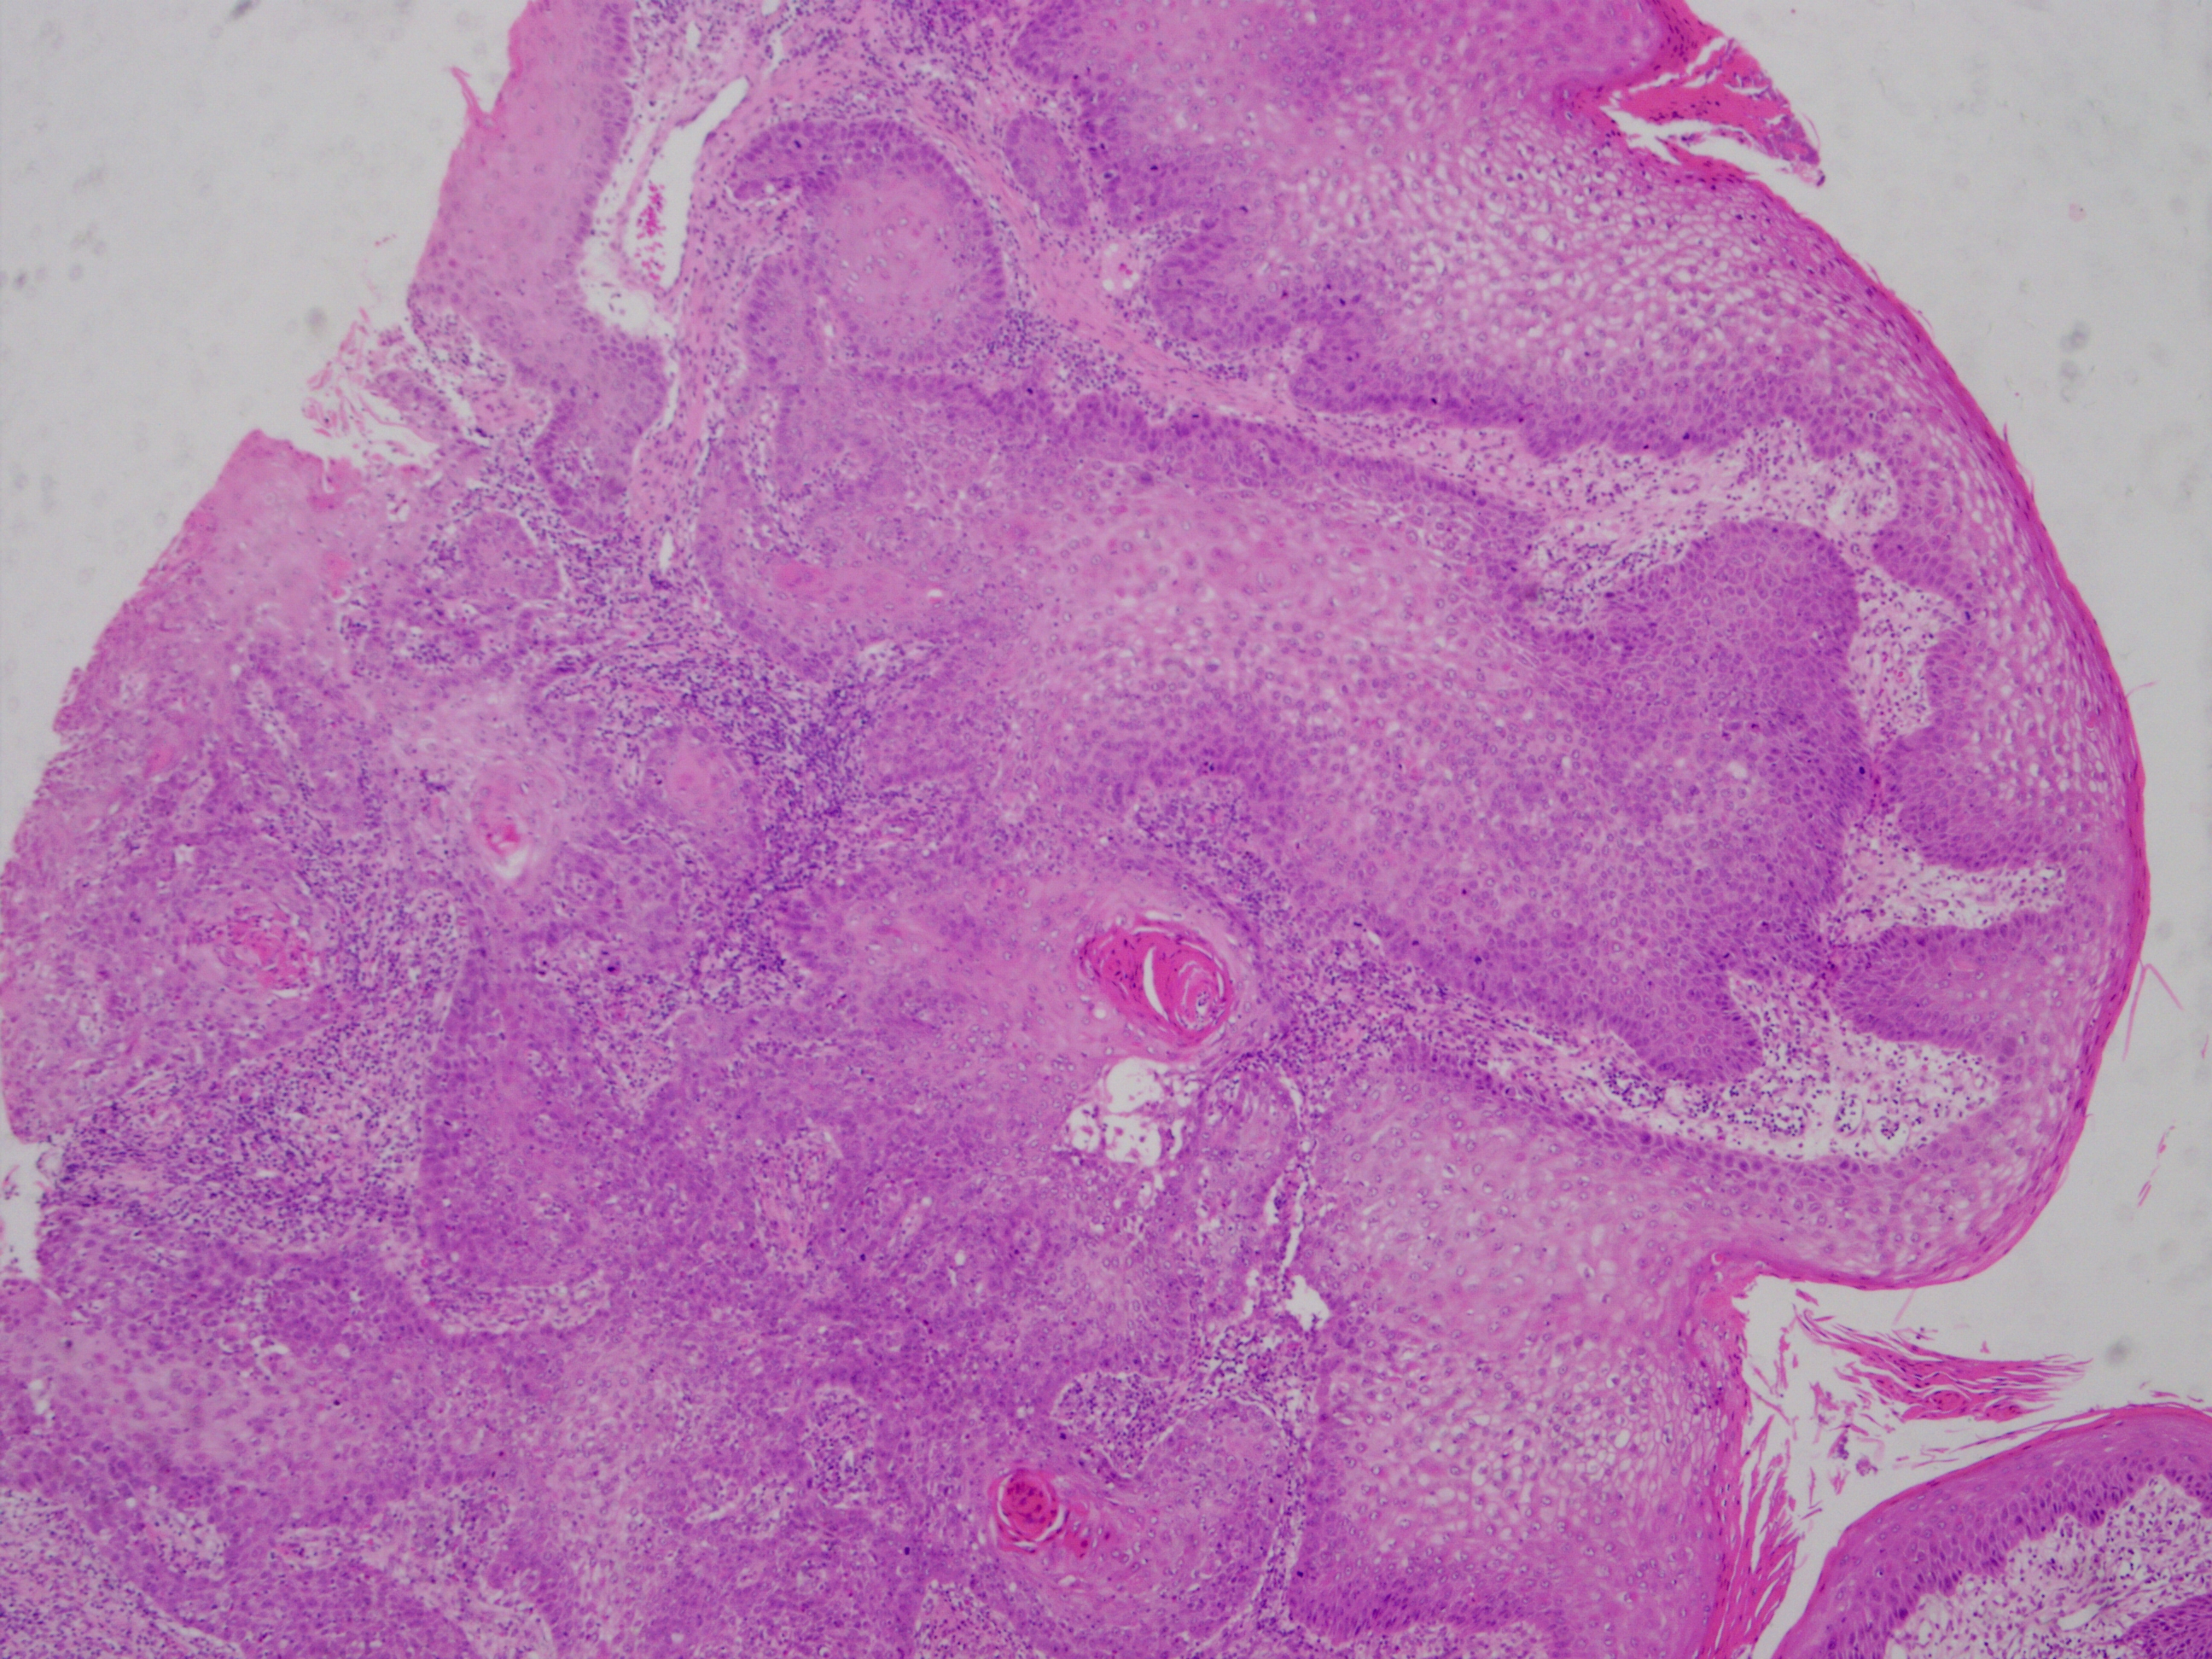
Image 1: H&E stain, 4× objective.
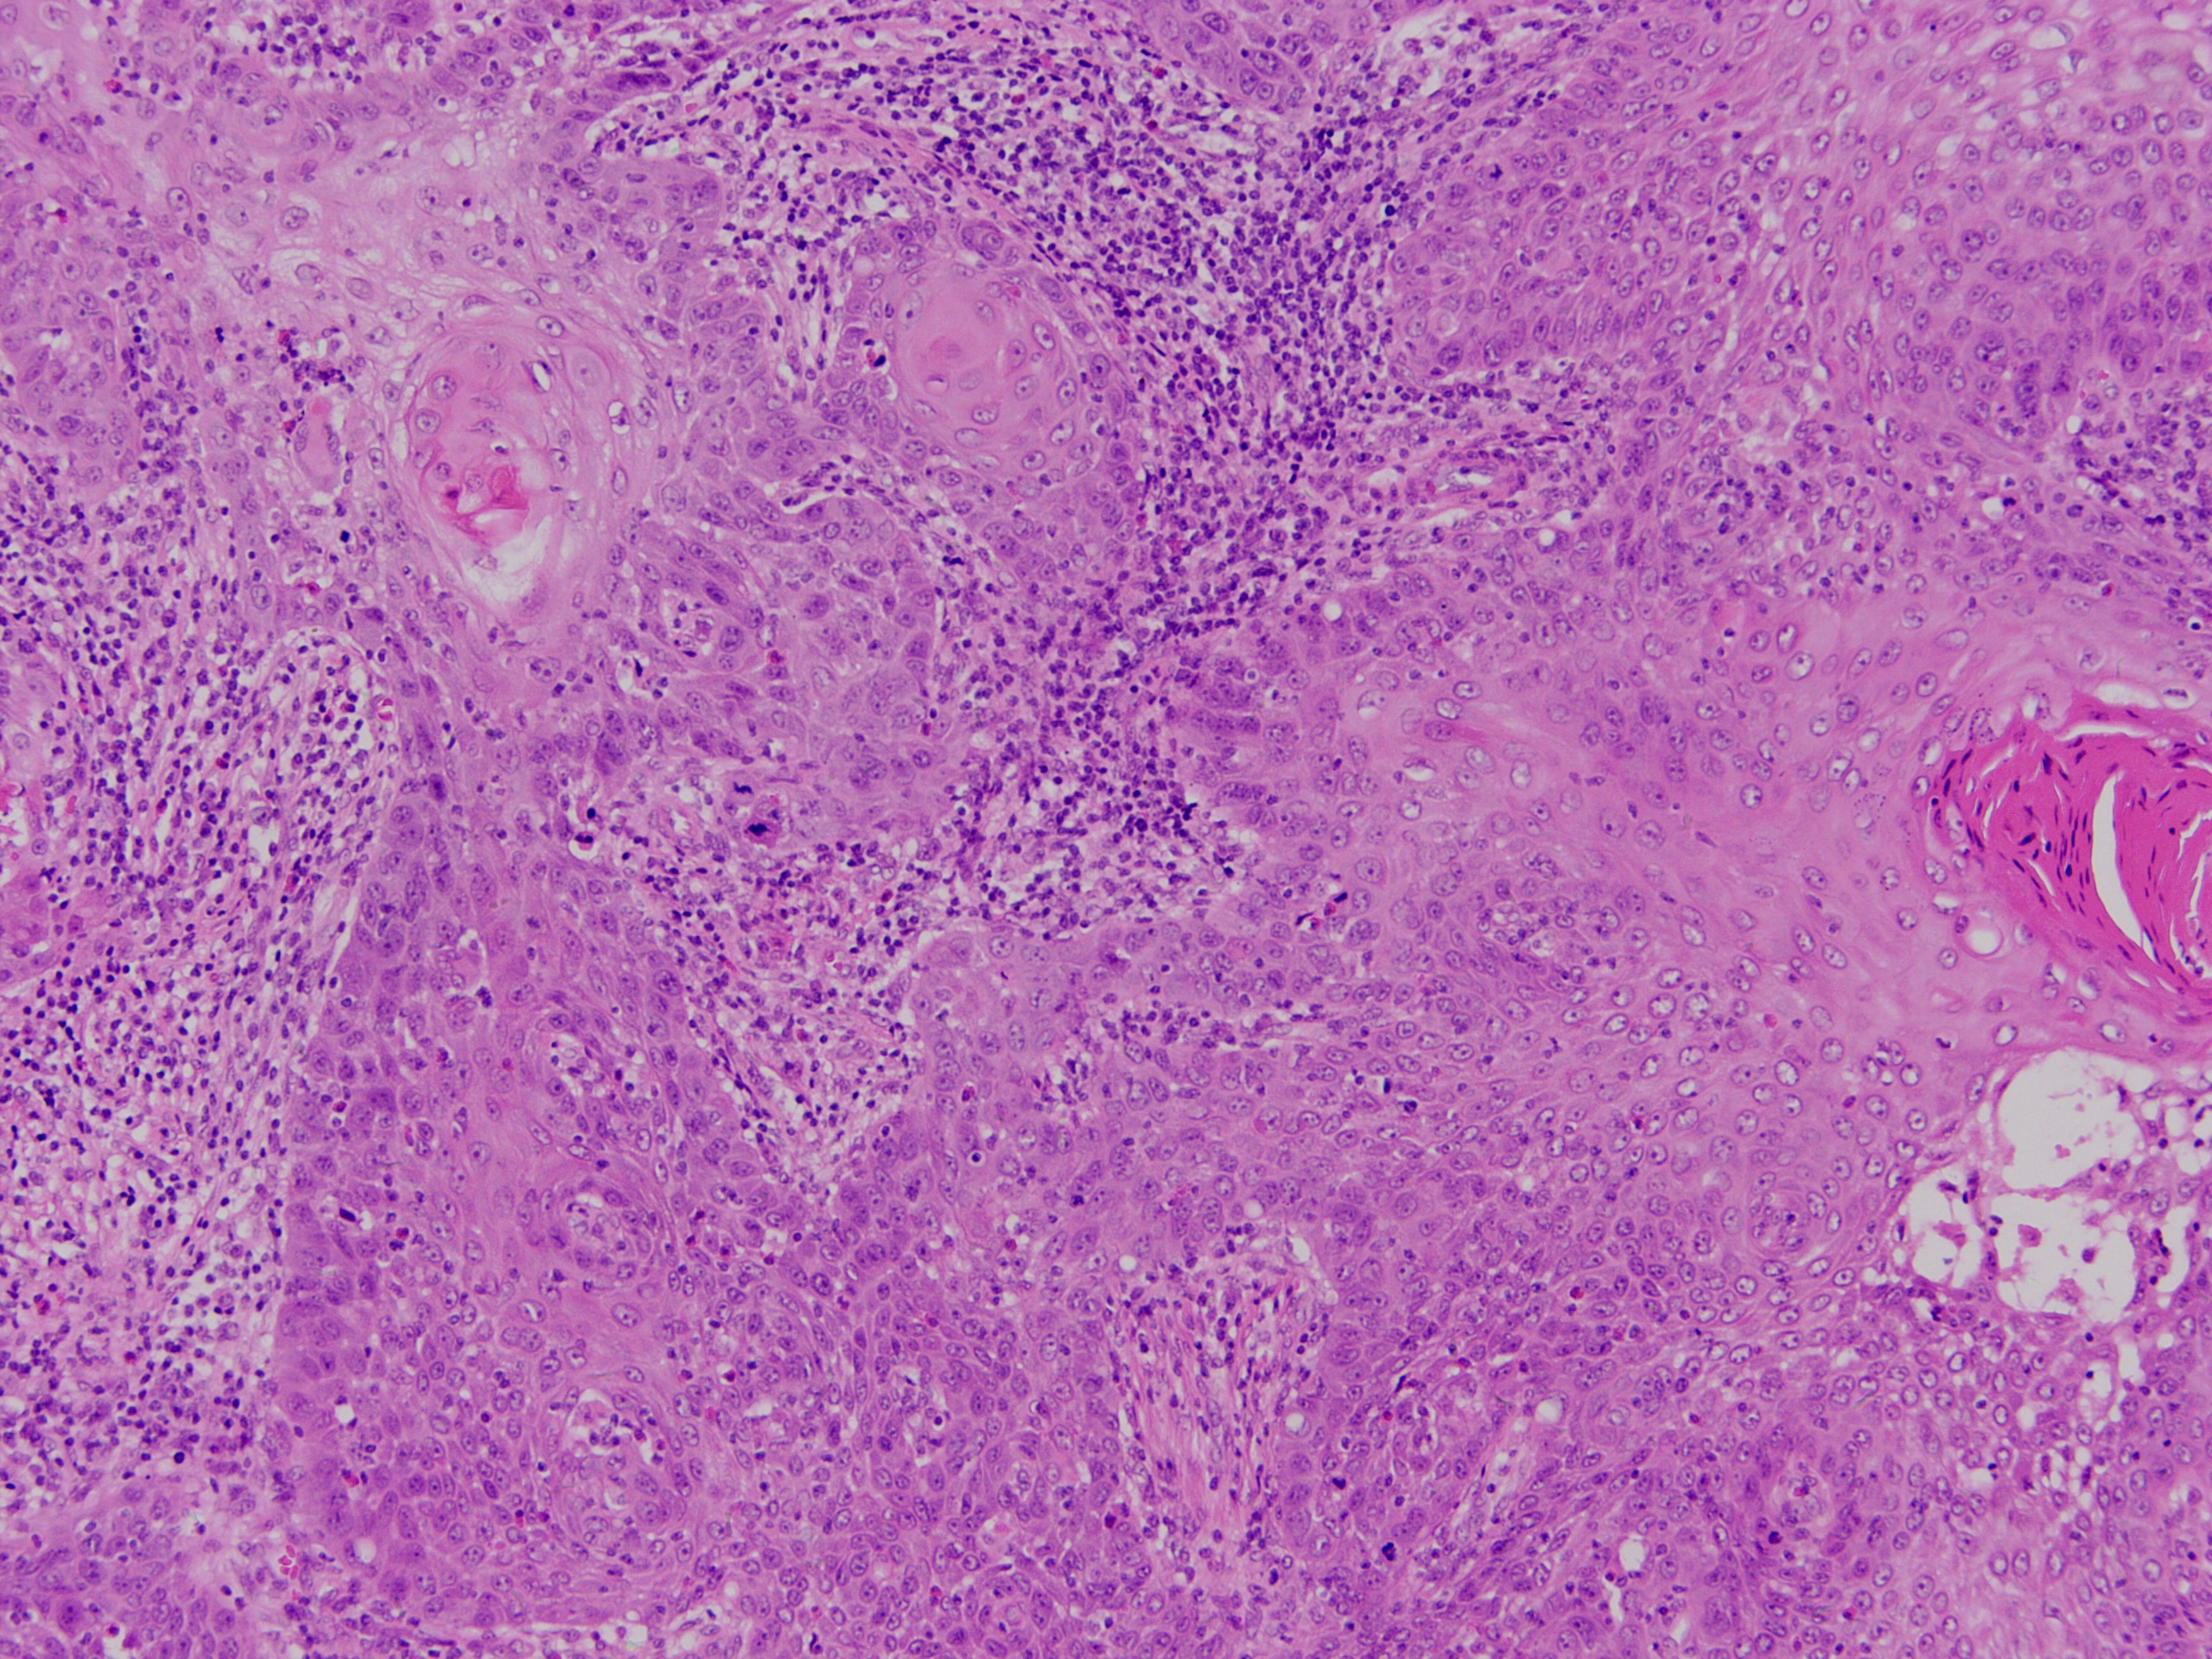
Image 2: H&E stain, 10× objective.
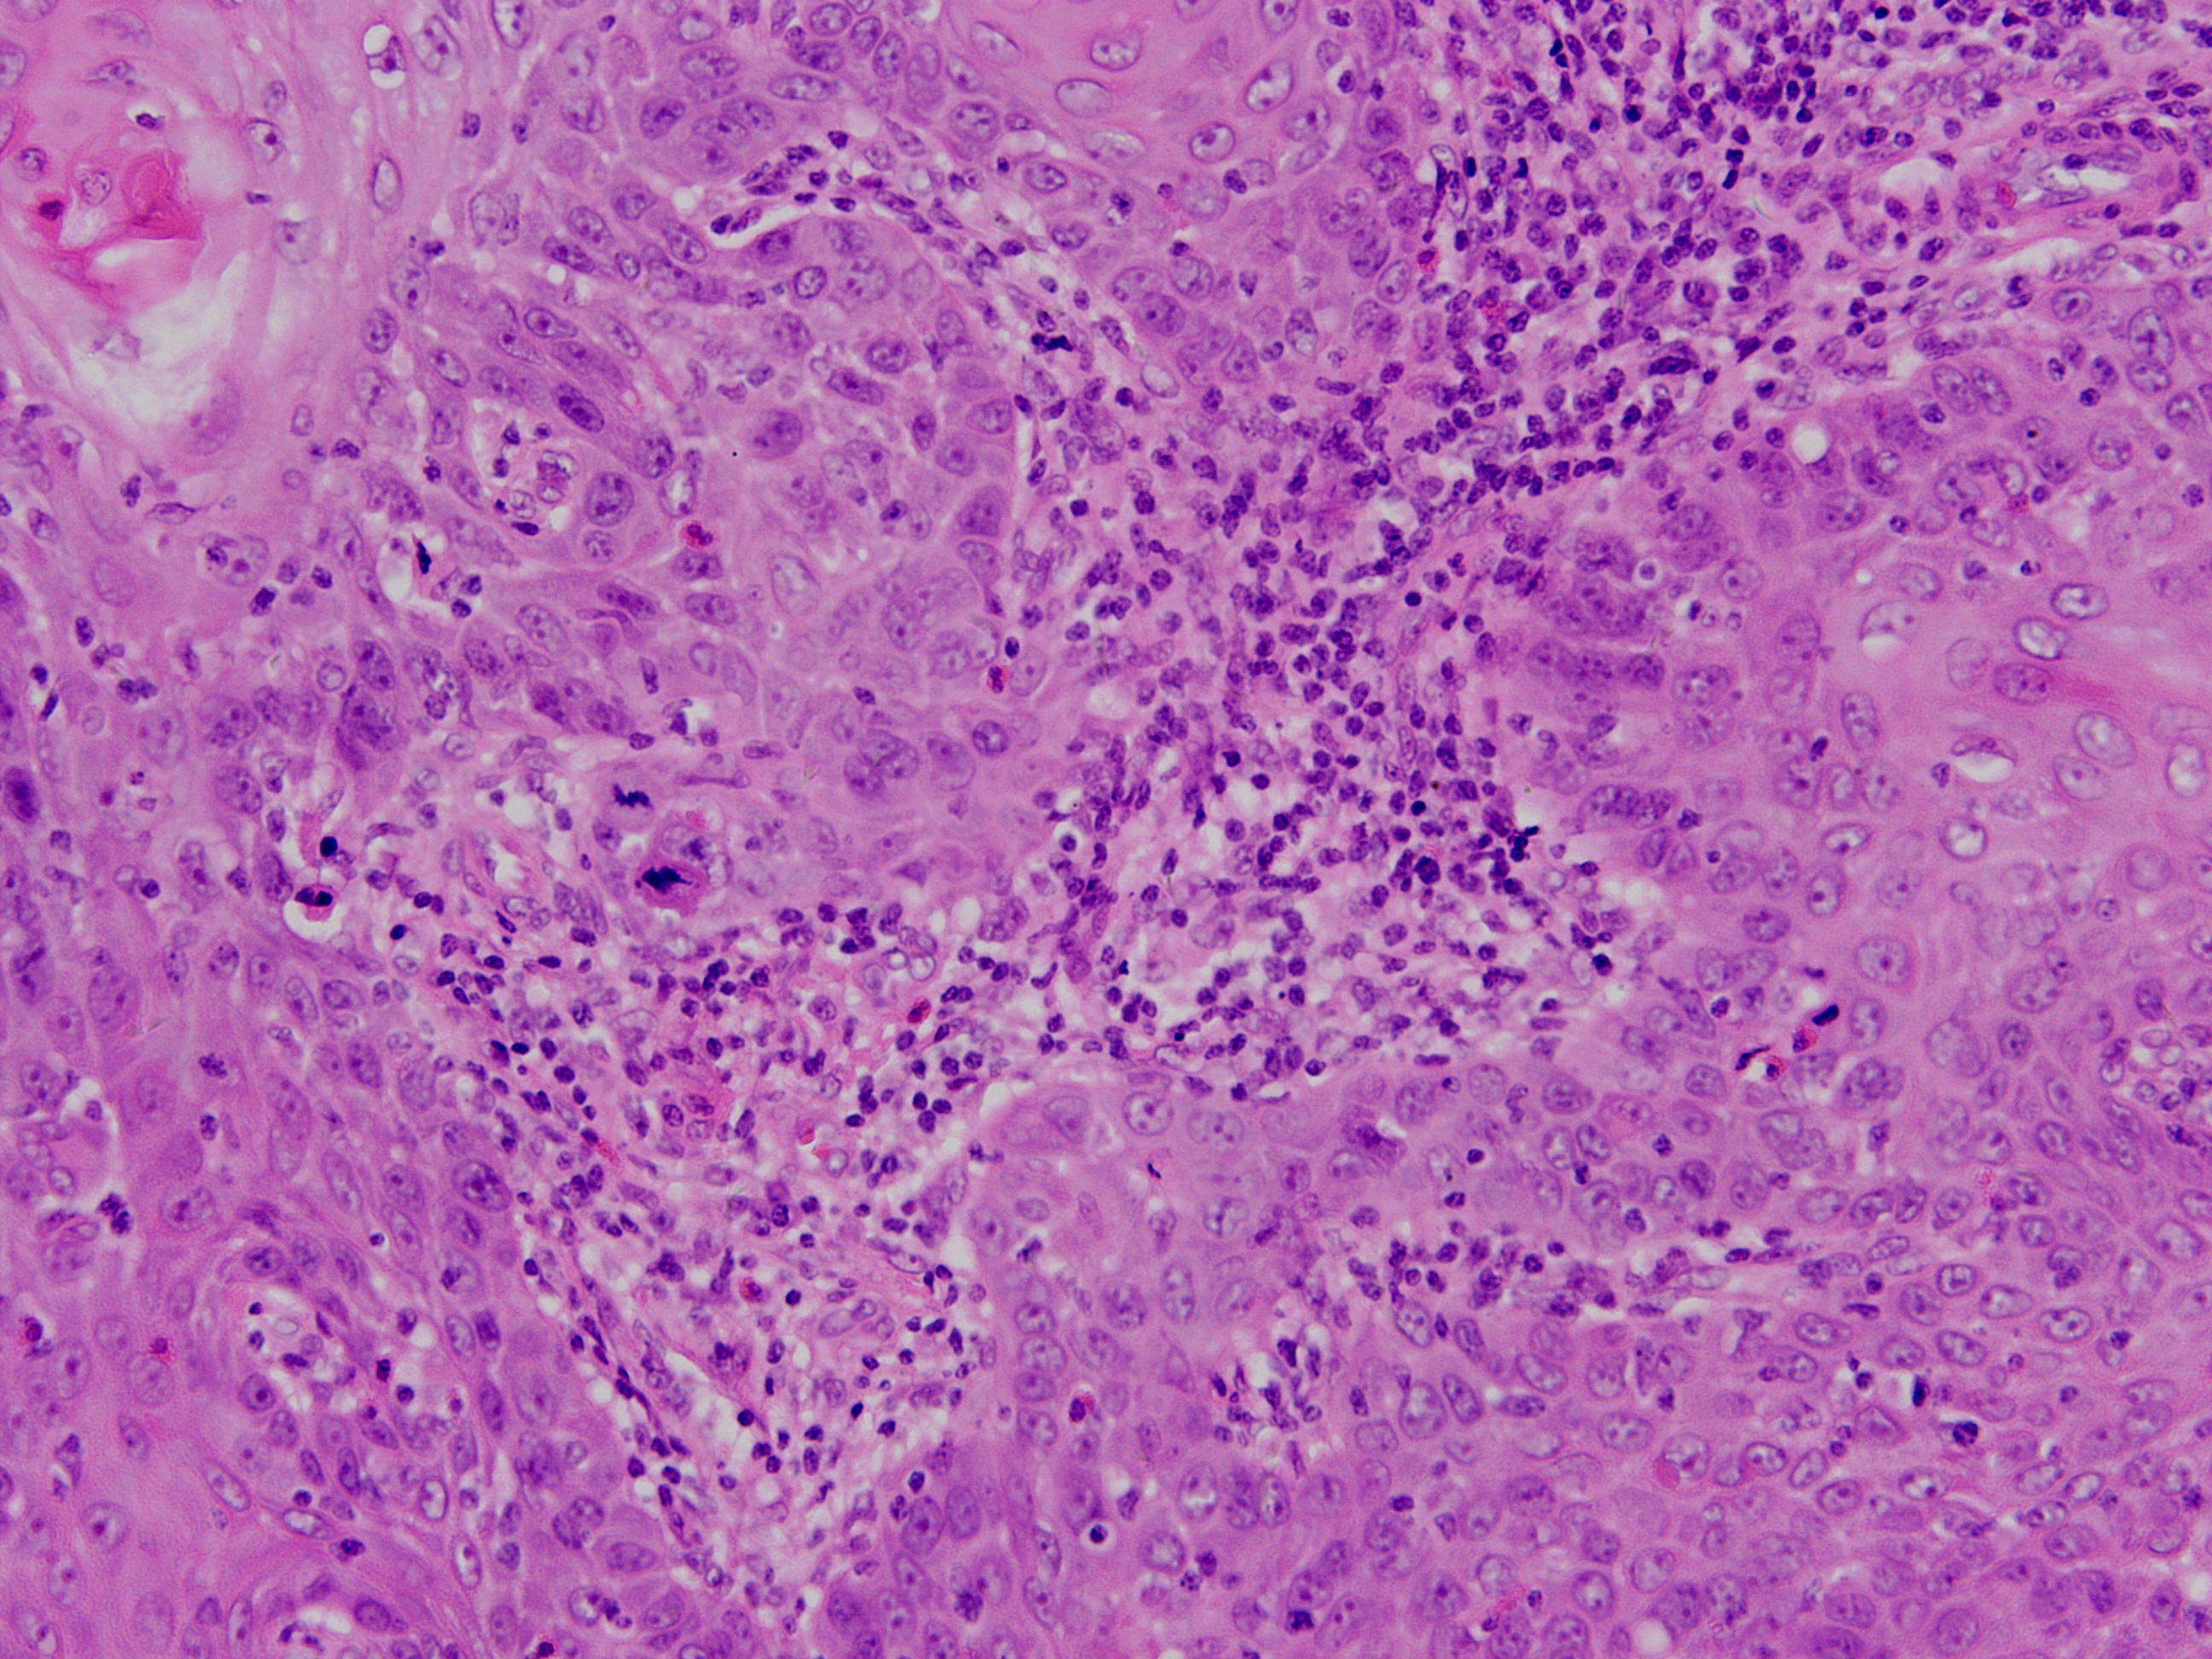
Image 3: H&E stain, 20× objective.
Hematoxylin and eosin section from the tongue, with the tumor photographed through the microscope.
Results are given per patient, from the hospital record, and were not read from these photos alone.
{"diagnosis": "squamous cell carcinoma", "differentiation": "well differentiated", "recorded_in_chart": {"perineural_invasion": false, "vascular_invasion": false, "lymph_node_metastasis": true, "surgical_margin": "clear of tumor"}}